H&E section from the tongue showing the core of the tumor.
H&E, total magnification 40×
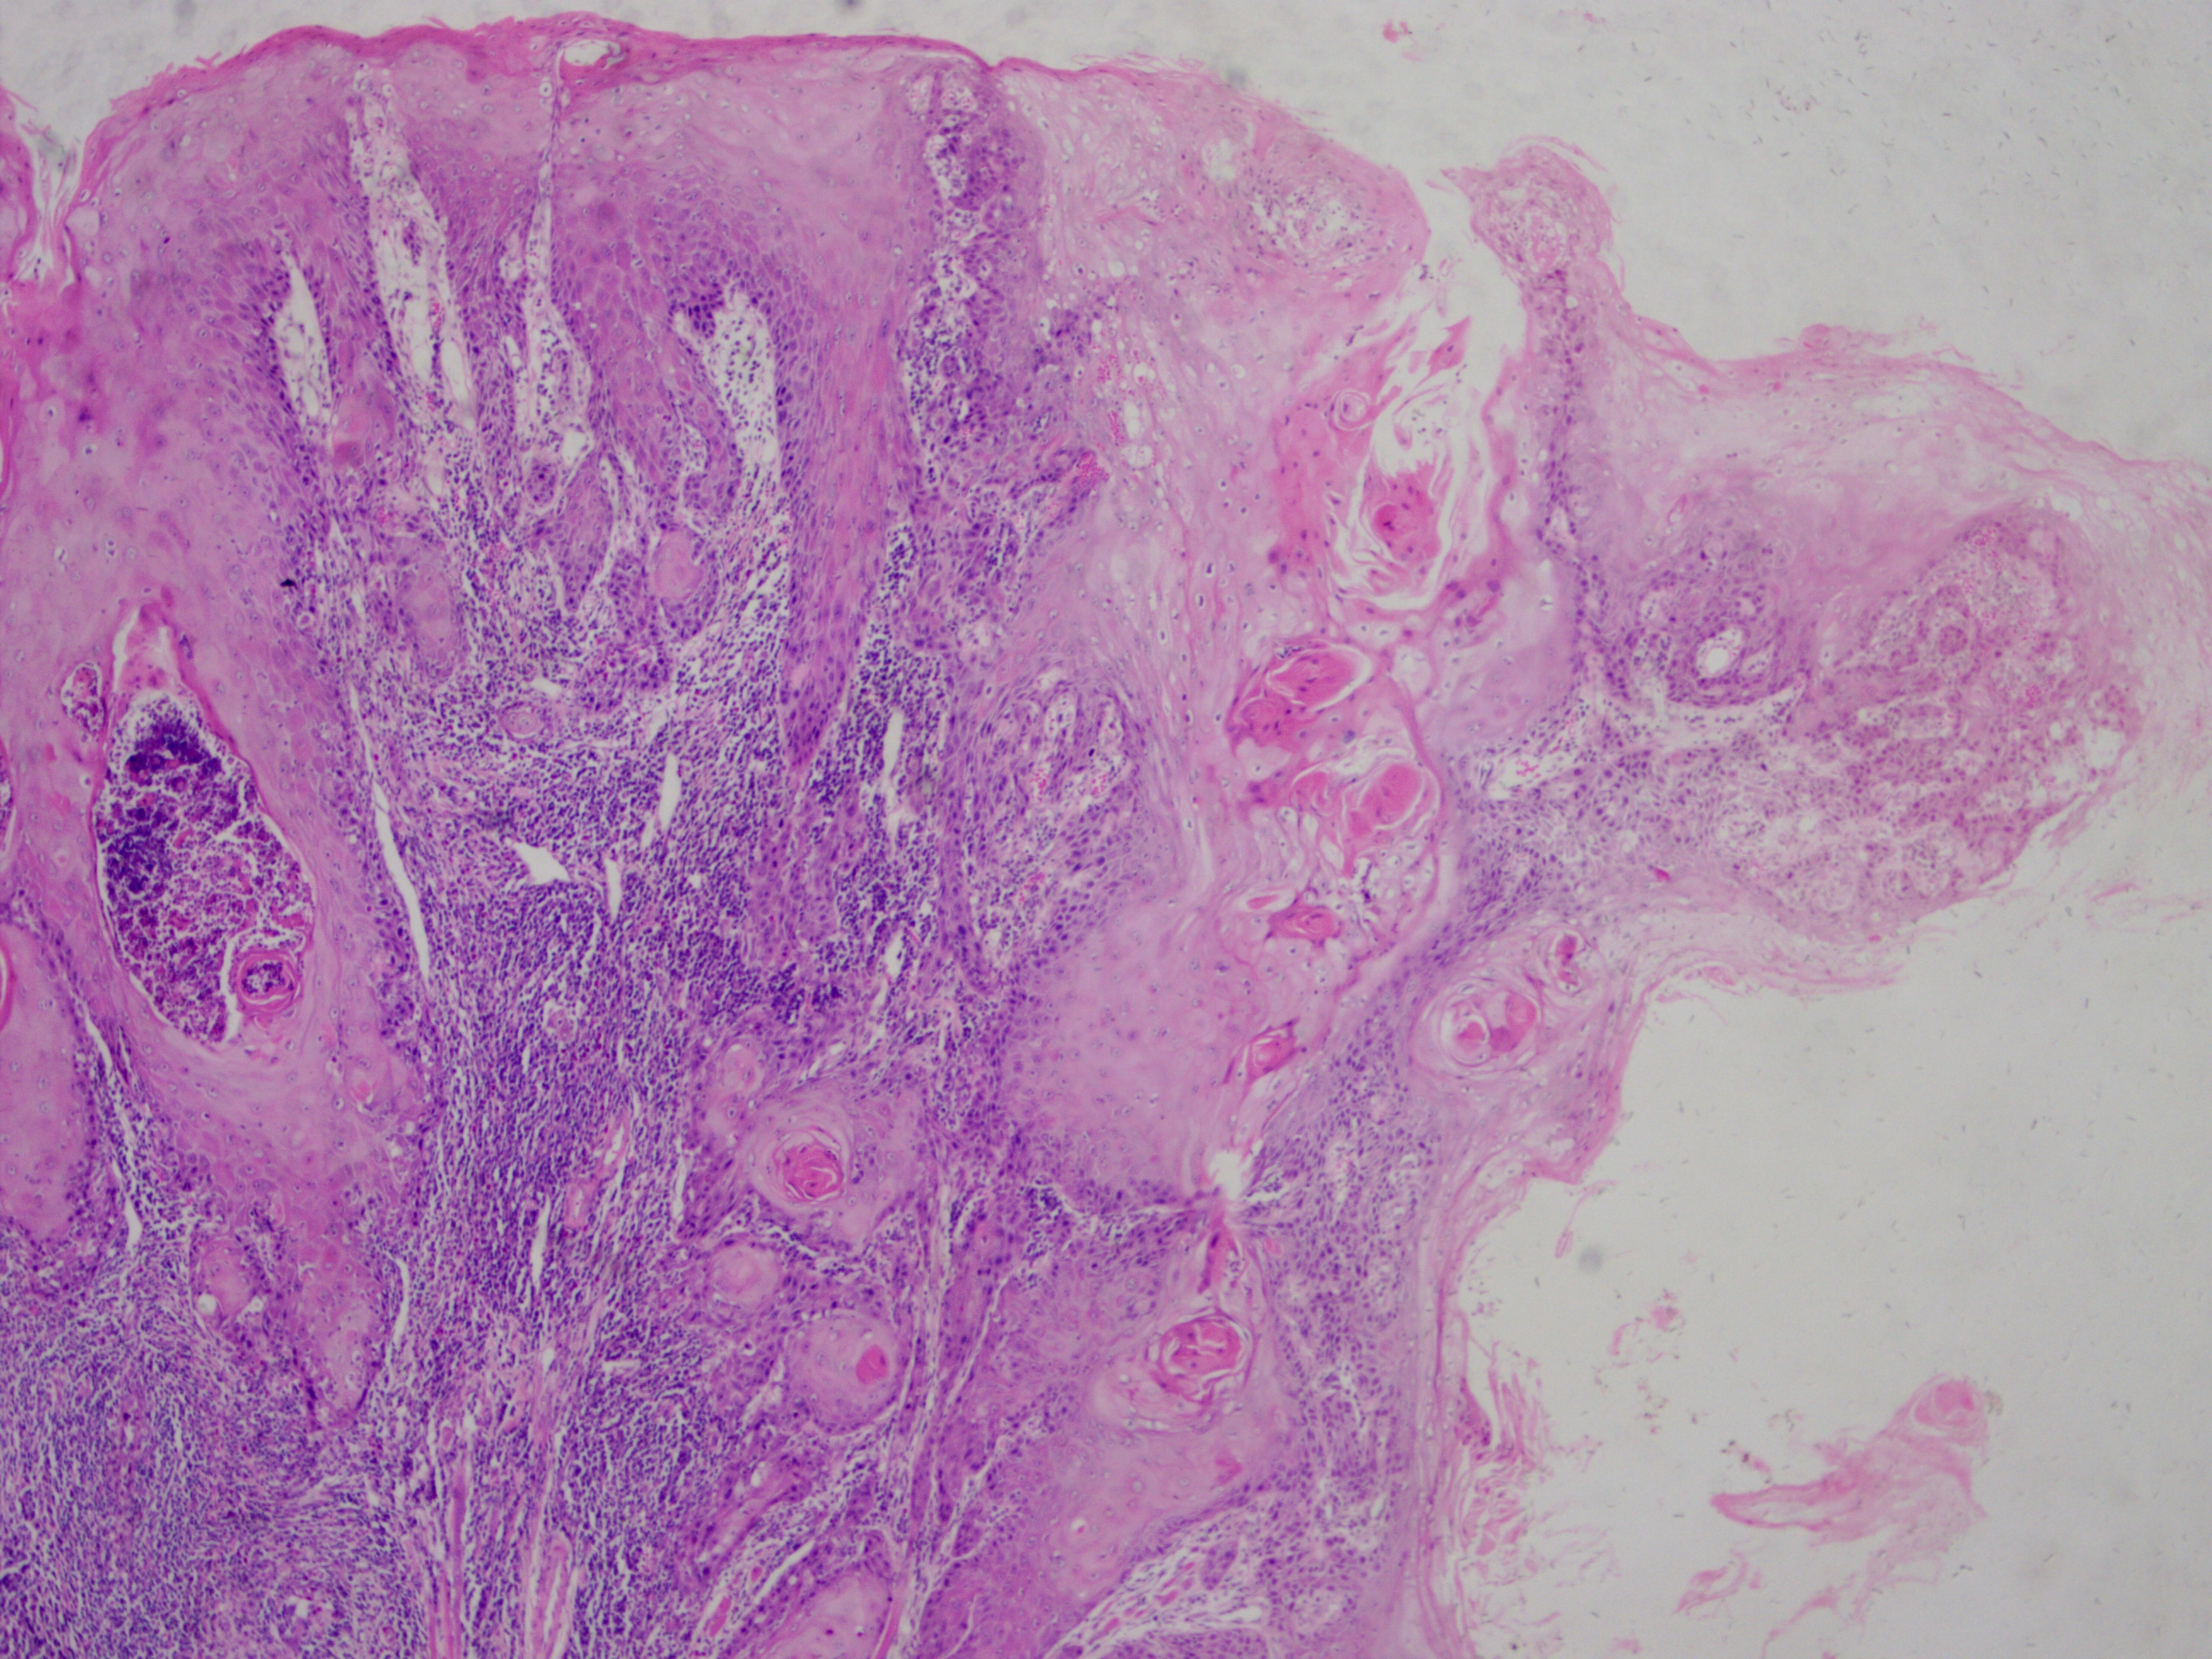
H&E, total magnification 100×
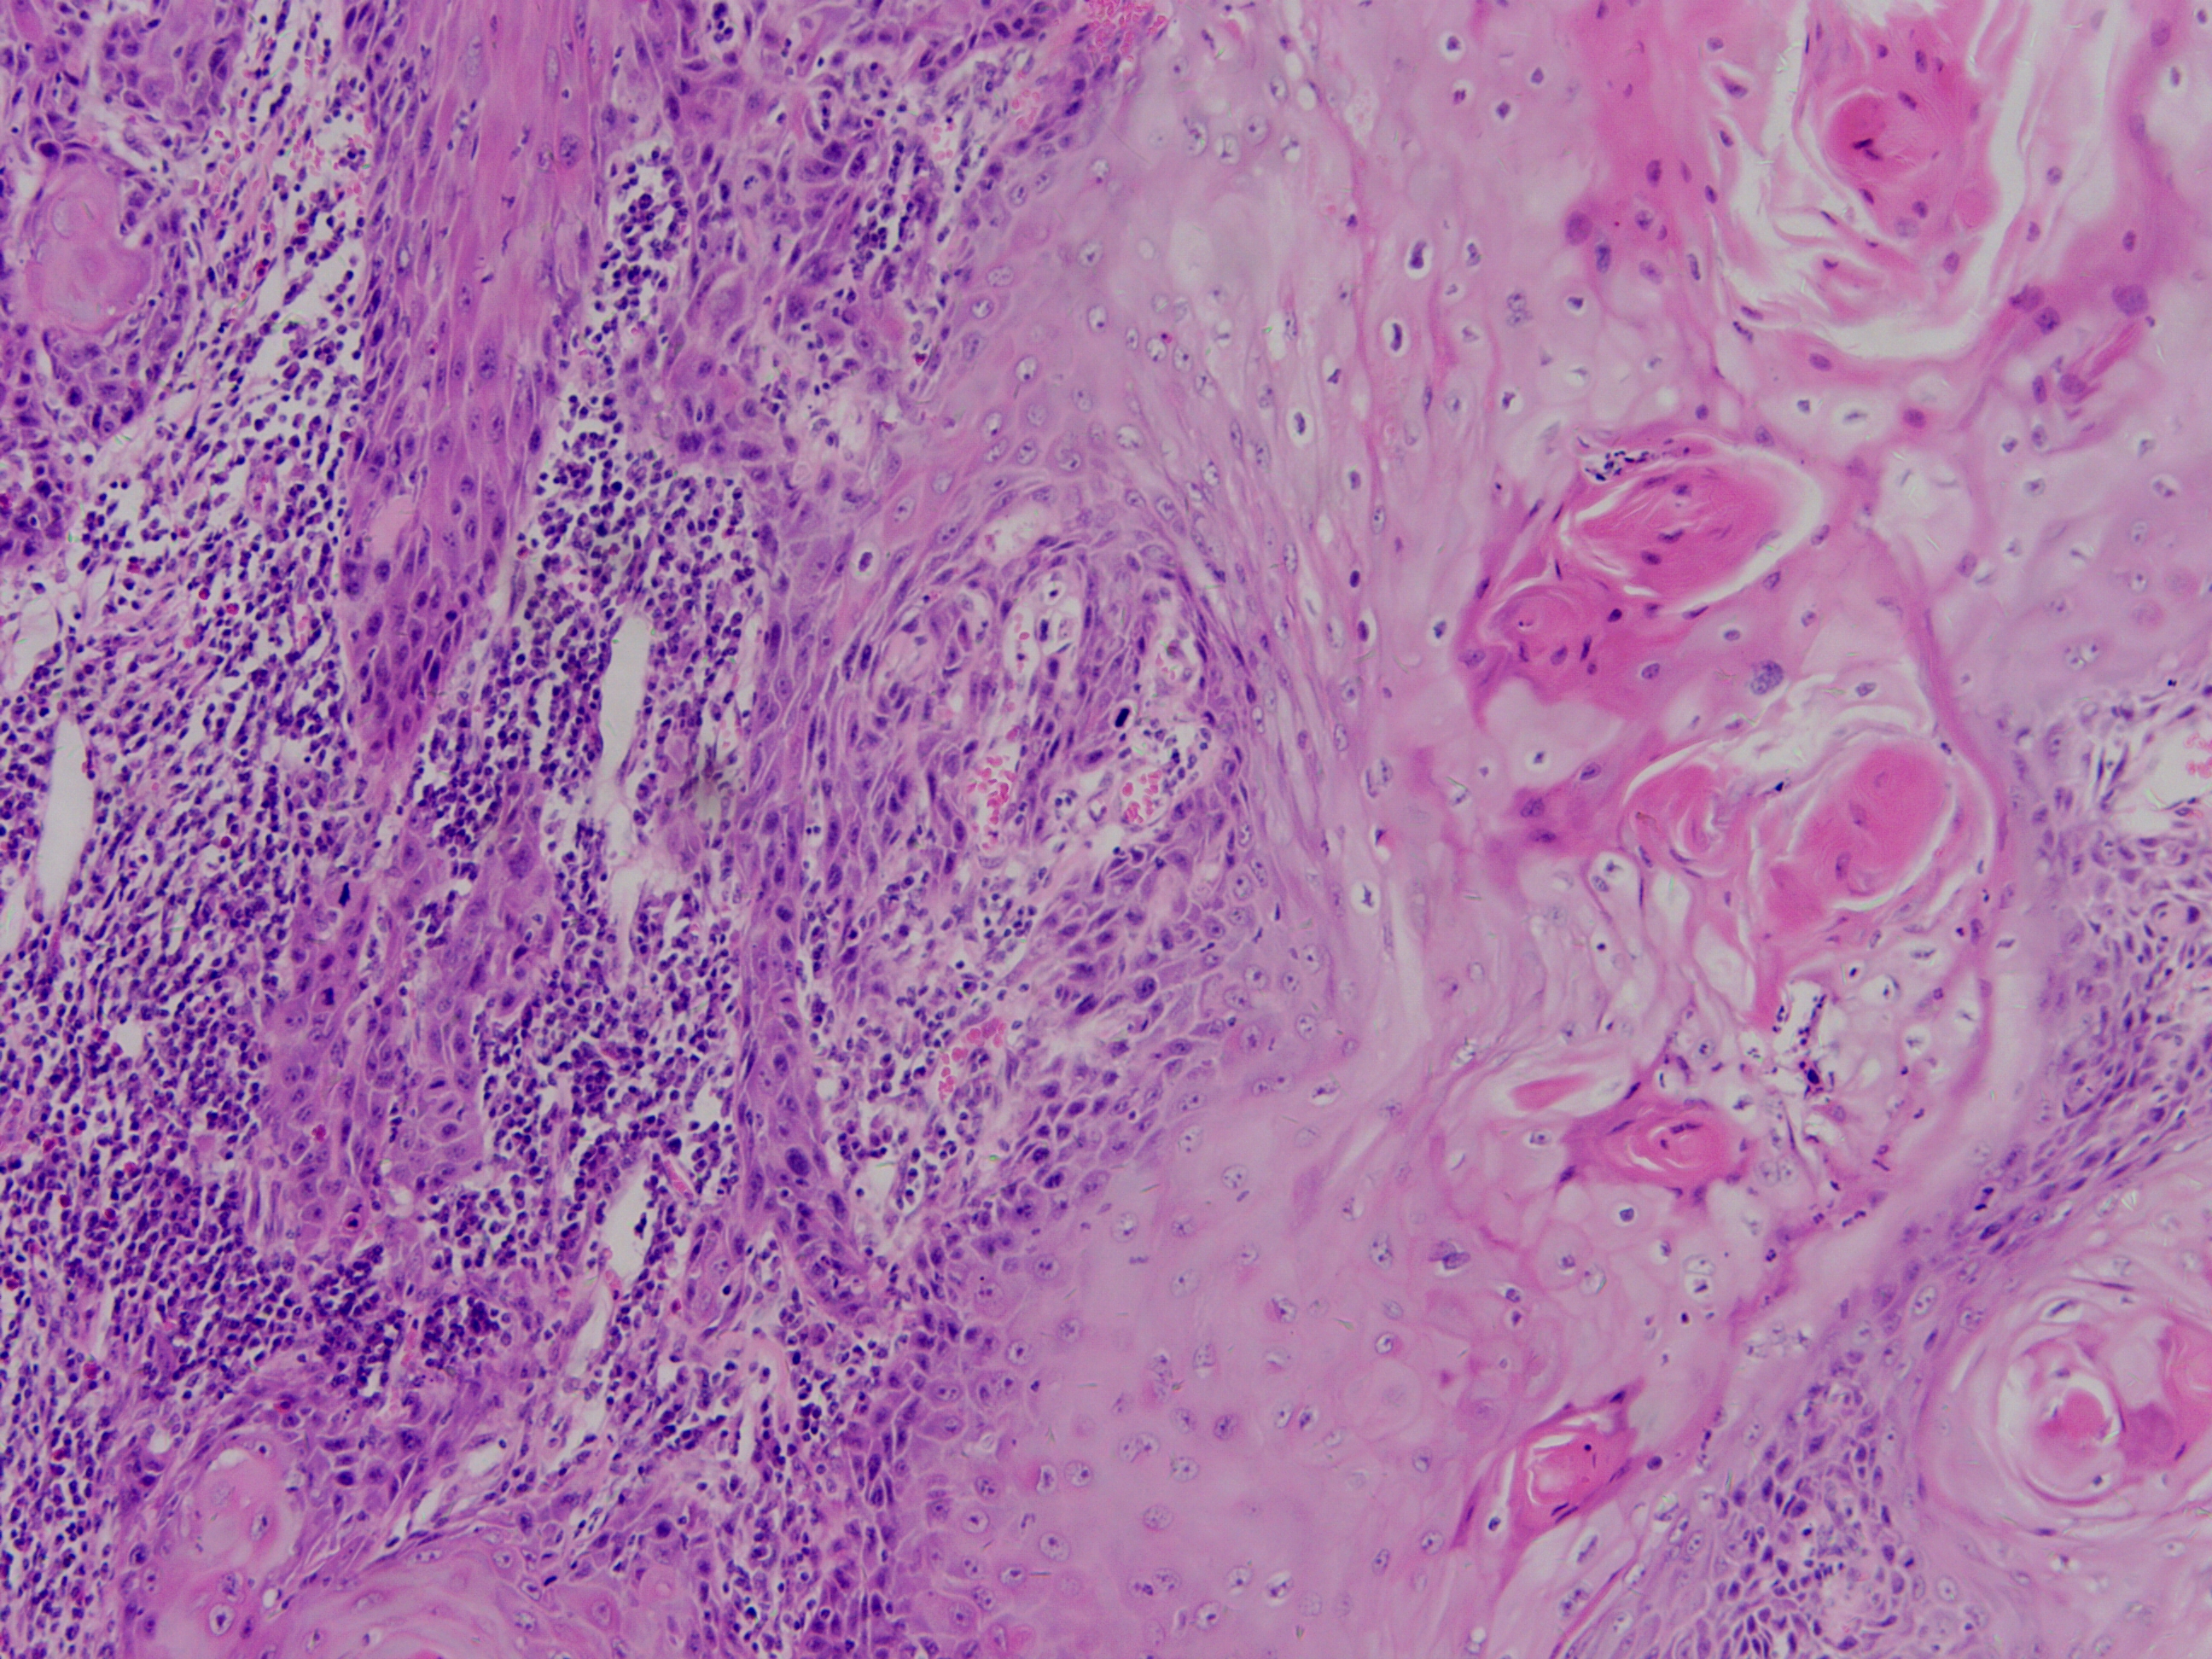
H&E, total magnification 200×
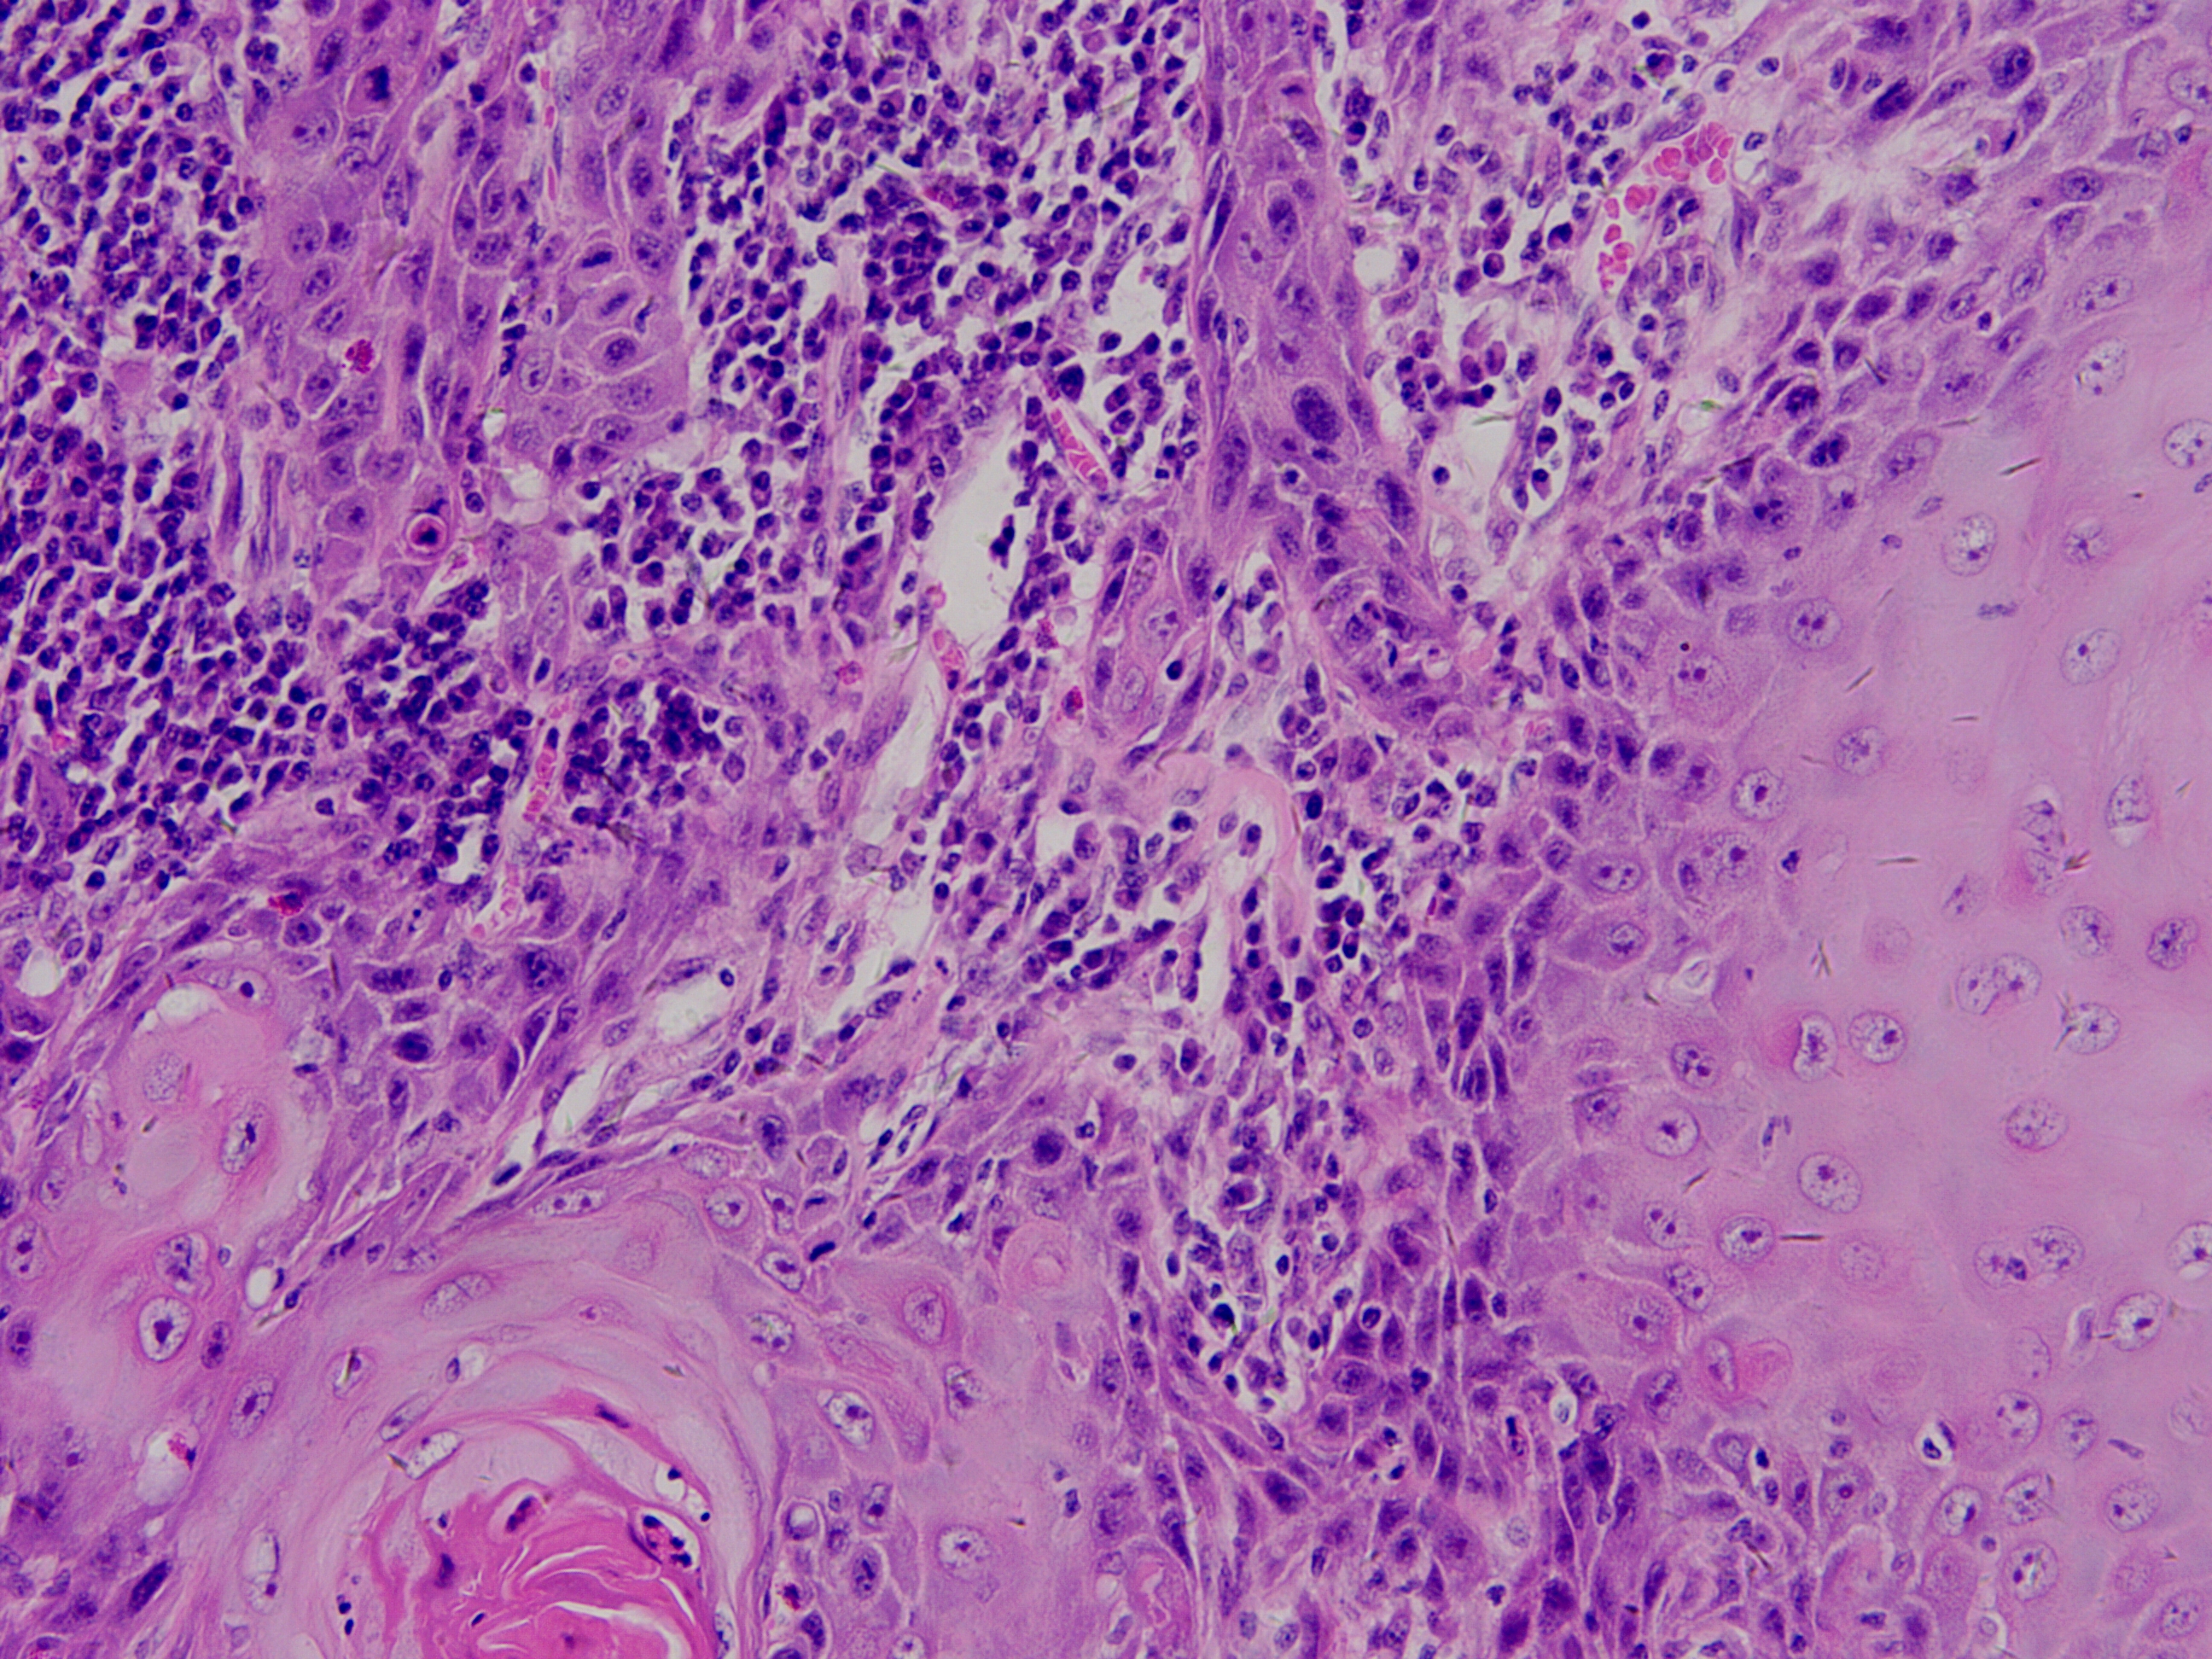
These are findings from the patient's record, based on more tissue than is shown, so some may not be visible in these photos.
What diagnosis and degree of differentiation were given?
Well differentiated squamous cell carcinoma of the tongue.
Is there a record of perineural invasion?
No.
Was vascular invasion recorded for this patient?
No.
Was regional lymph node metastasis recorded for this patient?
No, none was recorded.
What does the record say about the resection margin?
Negative.